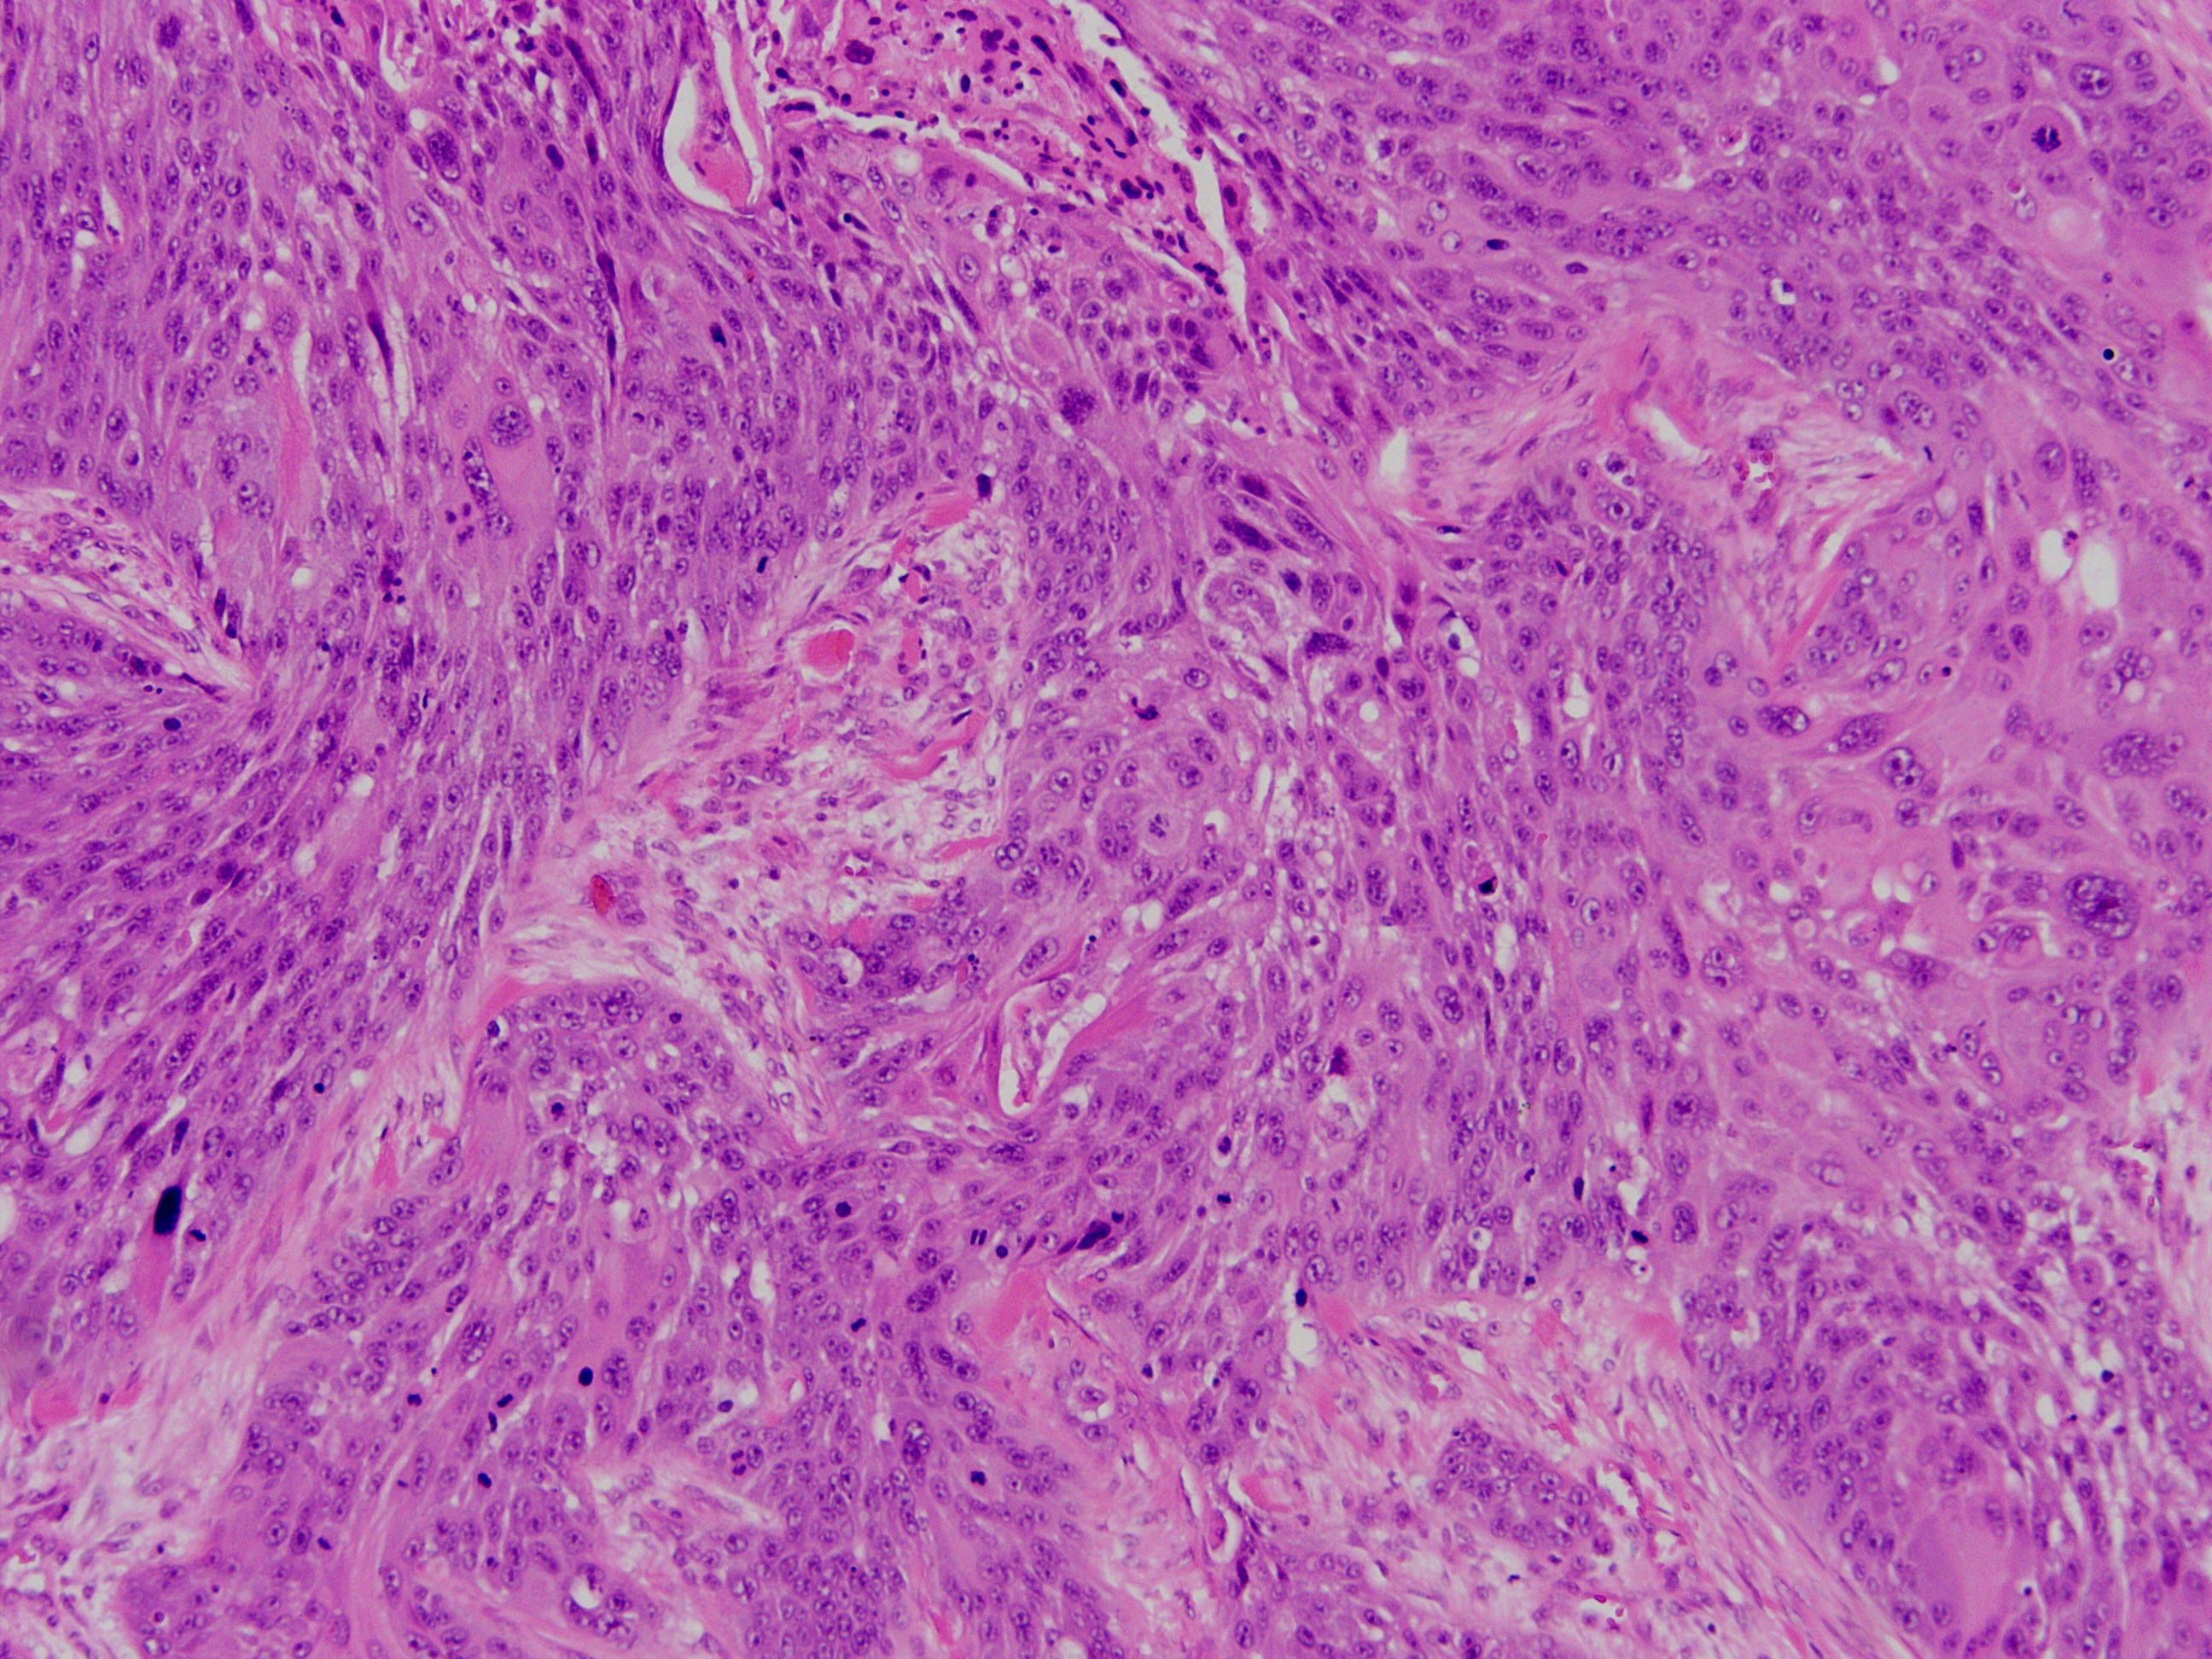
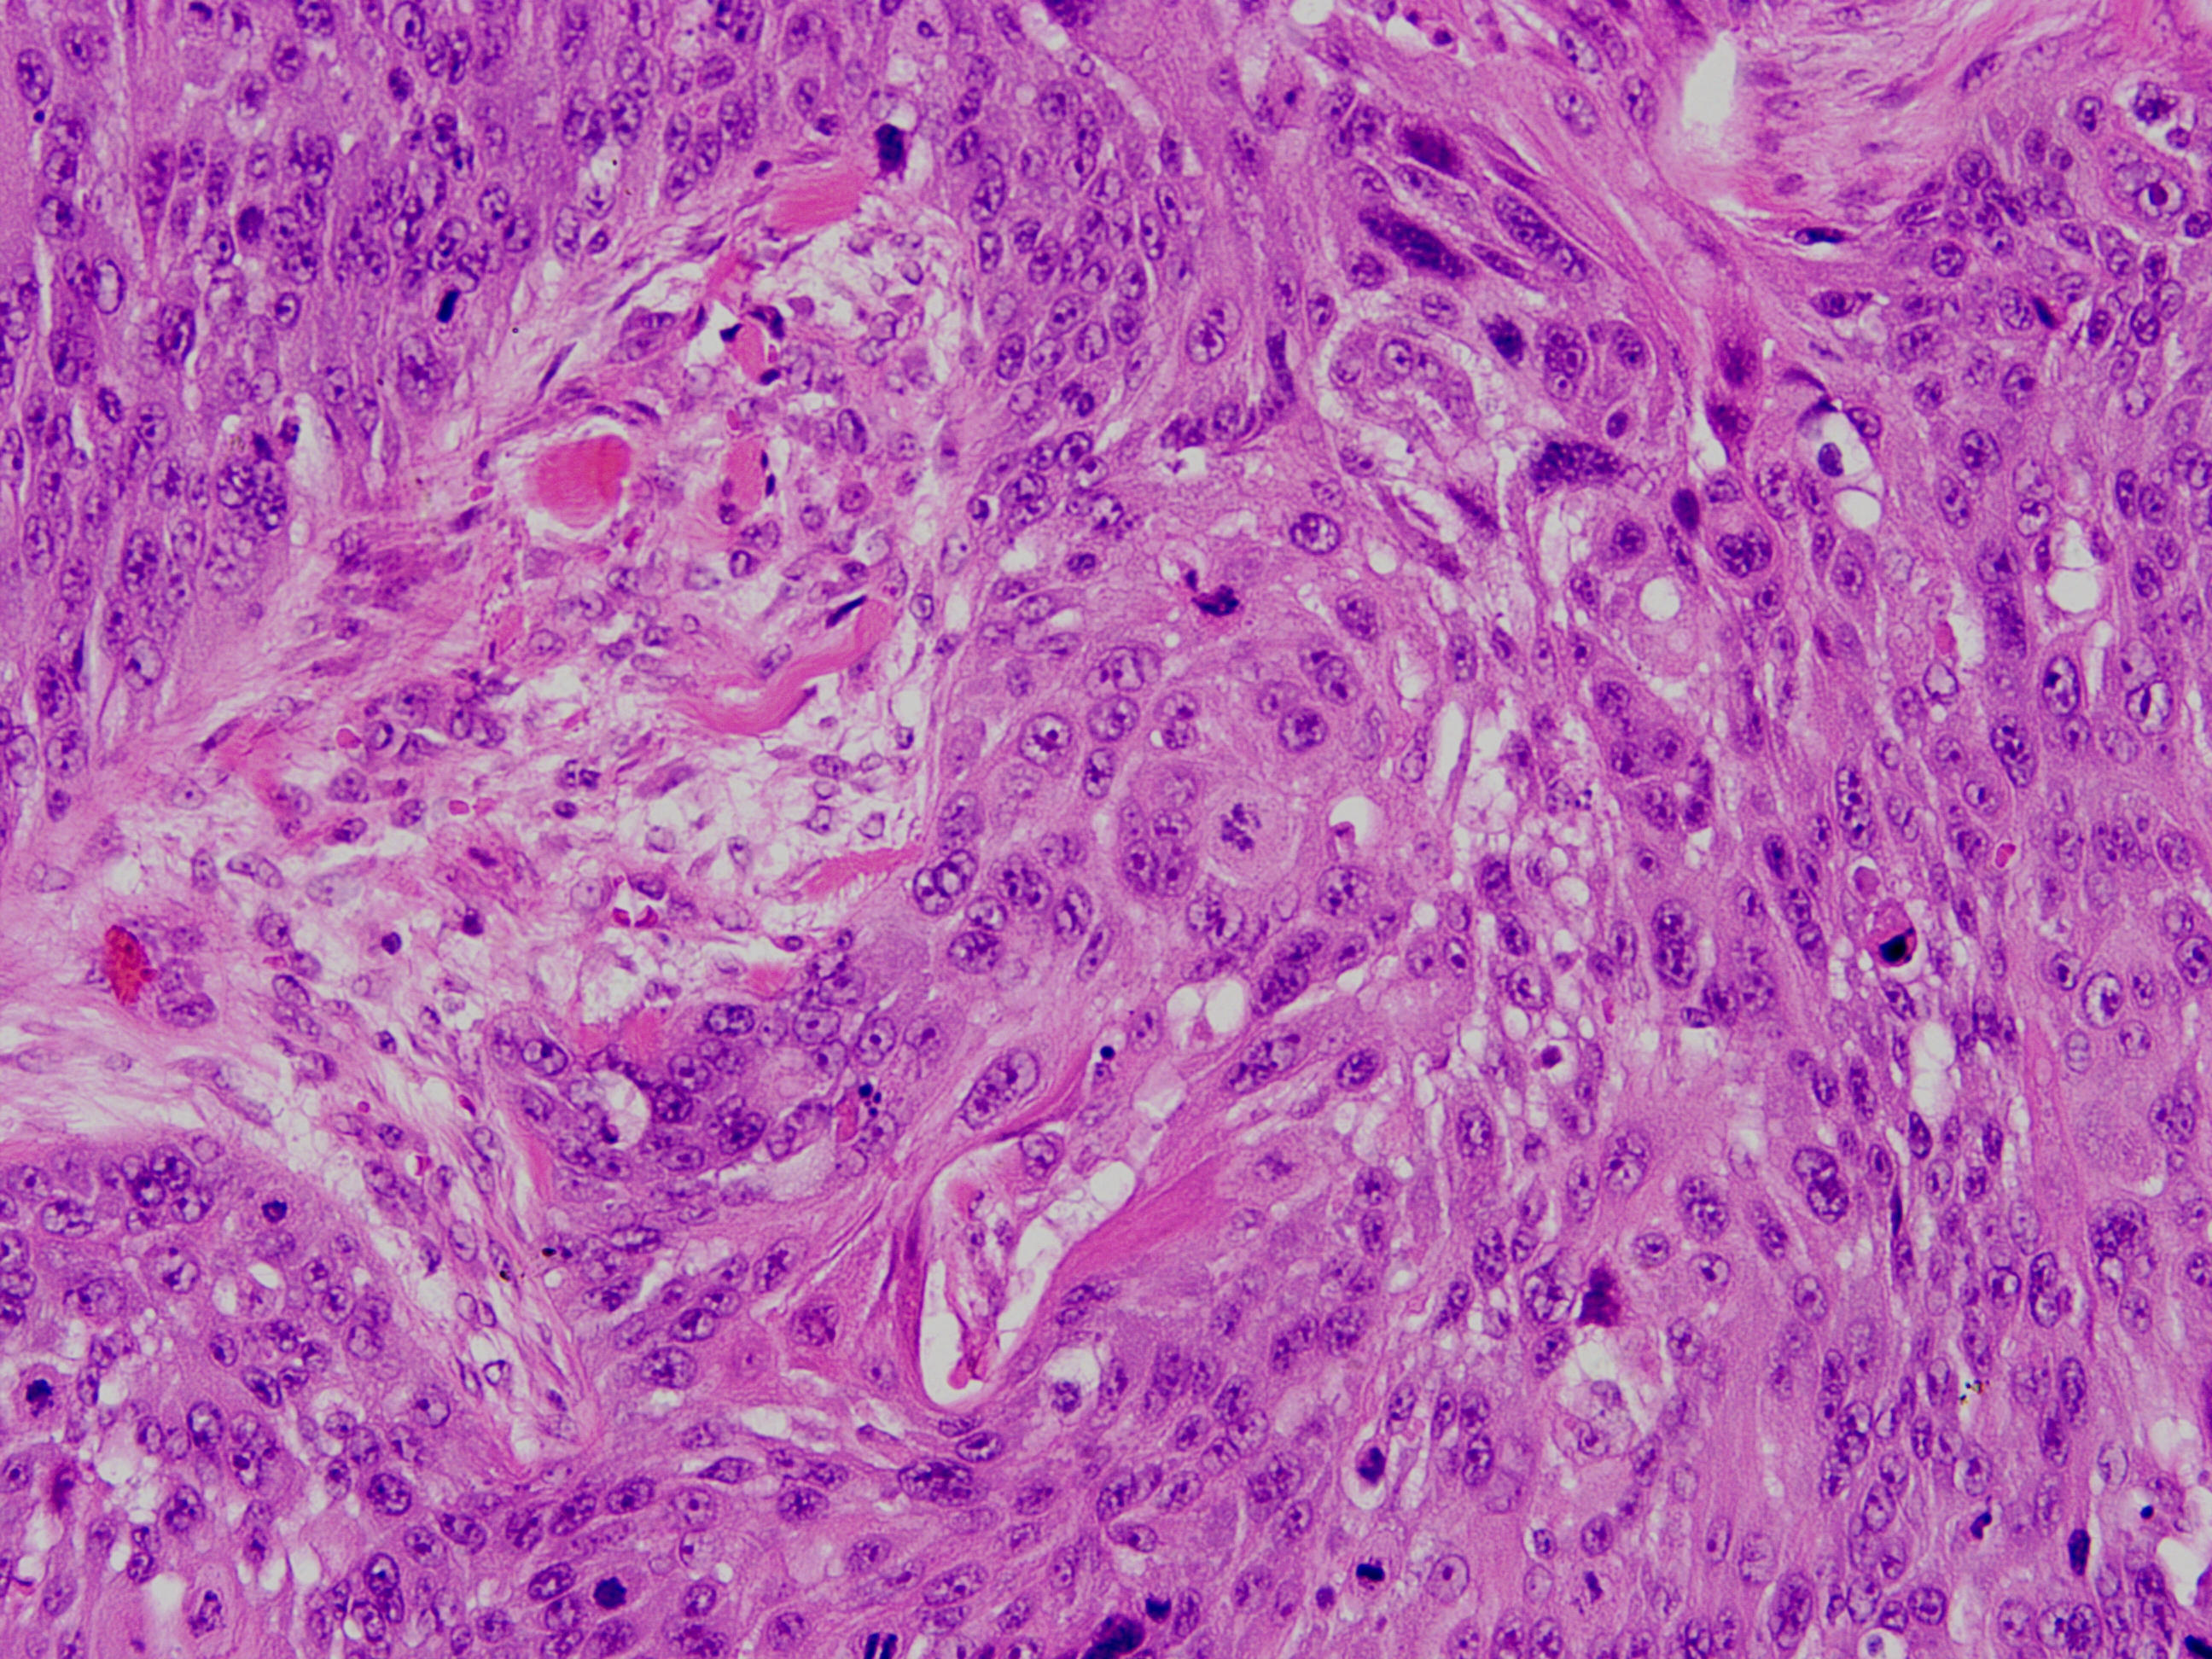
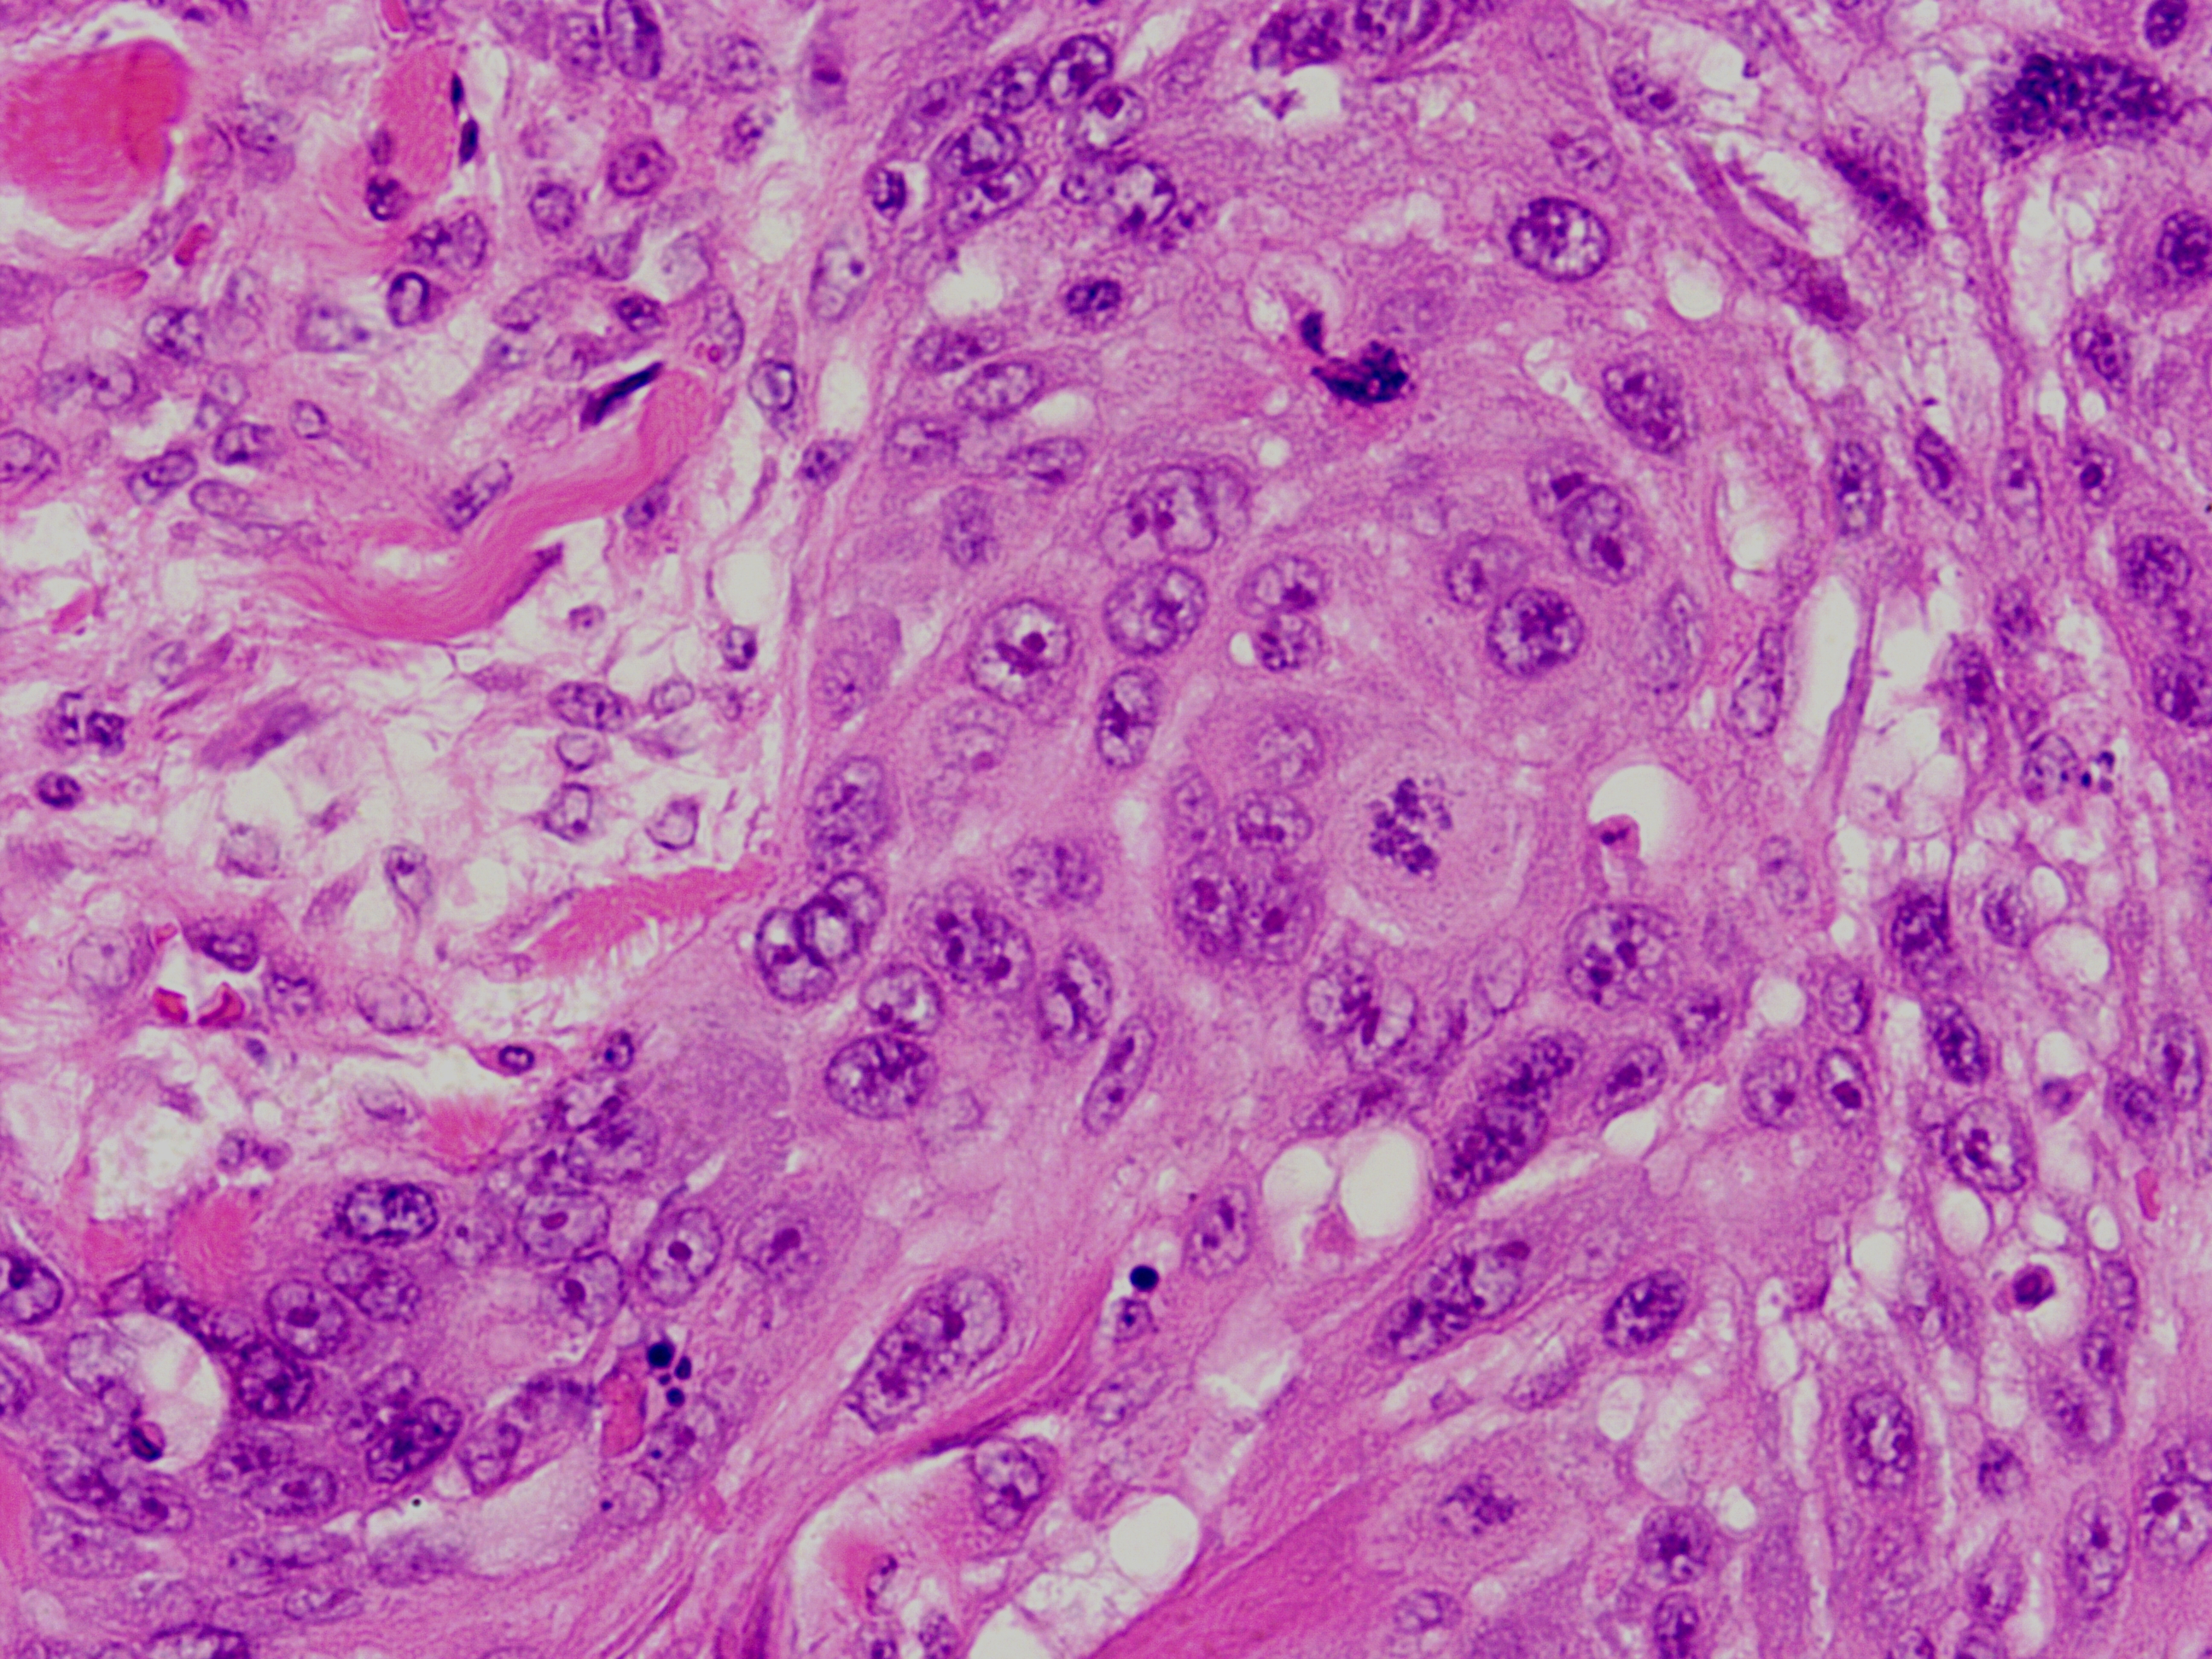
Three microscope photos: a lesion removed from the oral cavity or oropharynx, stained with H&E, showing the core of the tumor.
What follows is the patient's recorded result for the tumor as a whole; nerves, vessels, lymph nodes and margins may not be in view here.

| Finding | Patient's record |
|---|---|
| Diagnosis | squamous cell carcinoma |
| Tumor differentiation | poorly differentiated |
| Perineural invasion (PNI) | not recorded |
| Vascular invasion | not recorded |
| Lymph node metastasis | recorded |
| Surgical margin | clear of tumor |